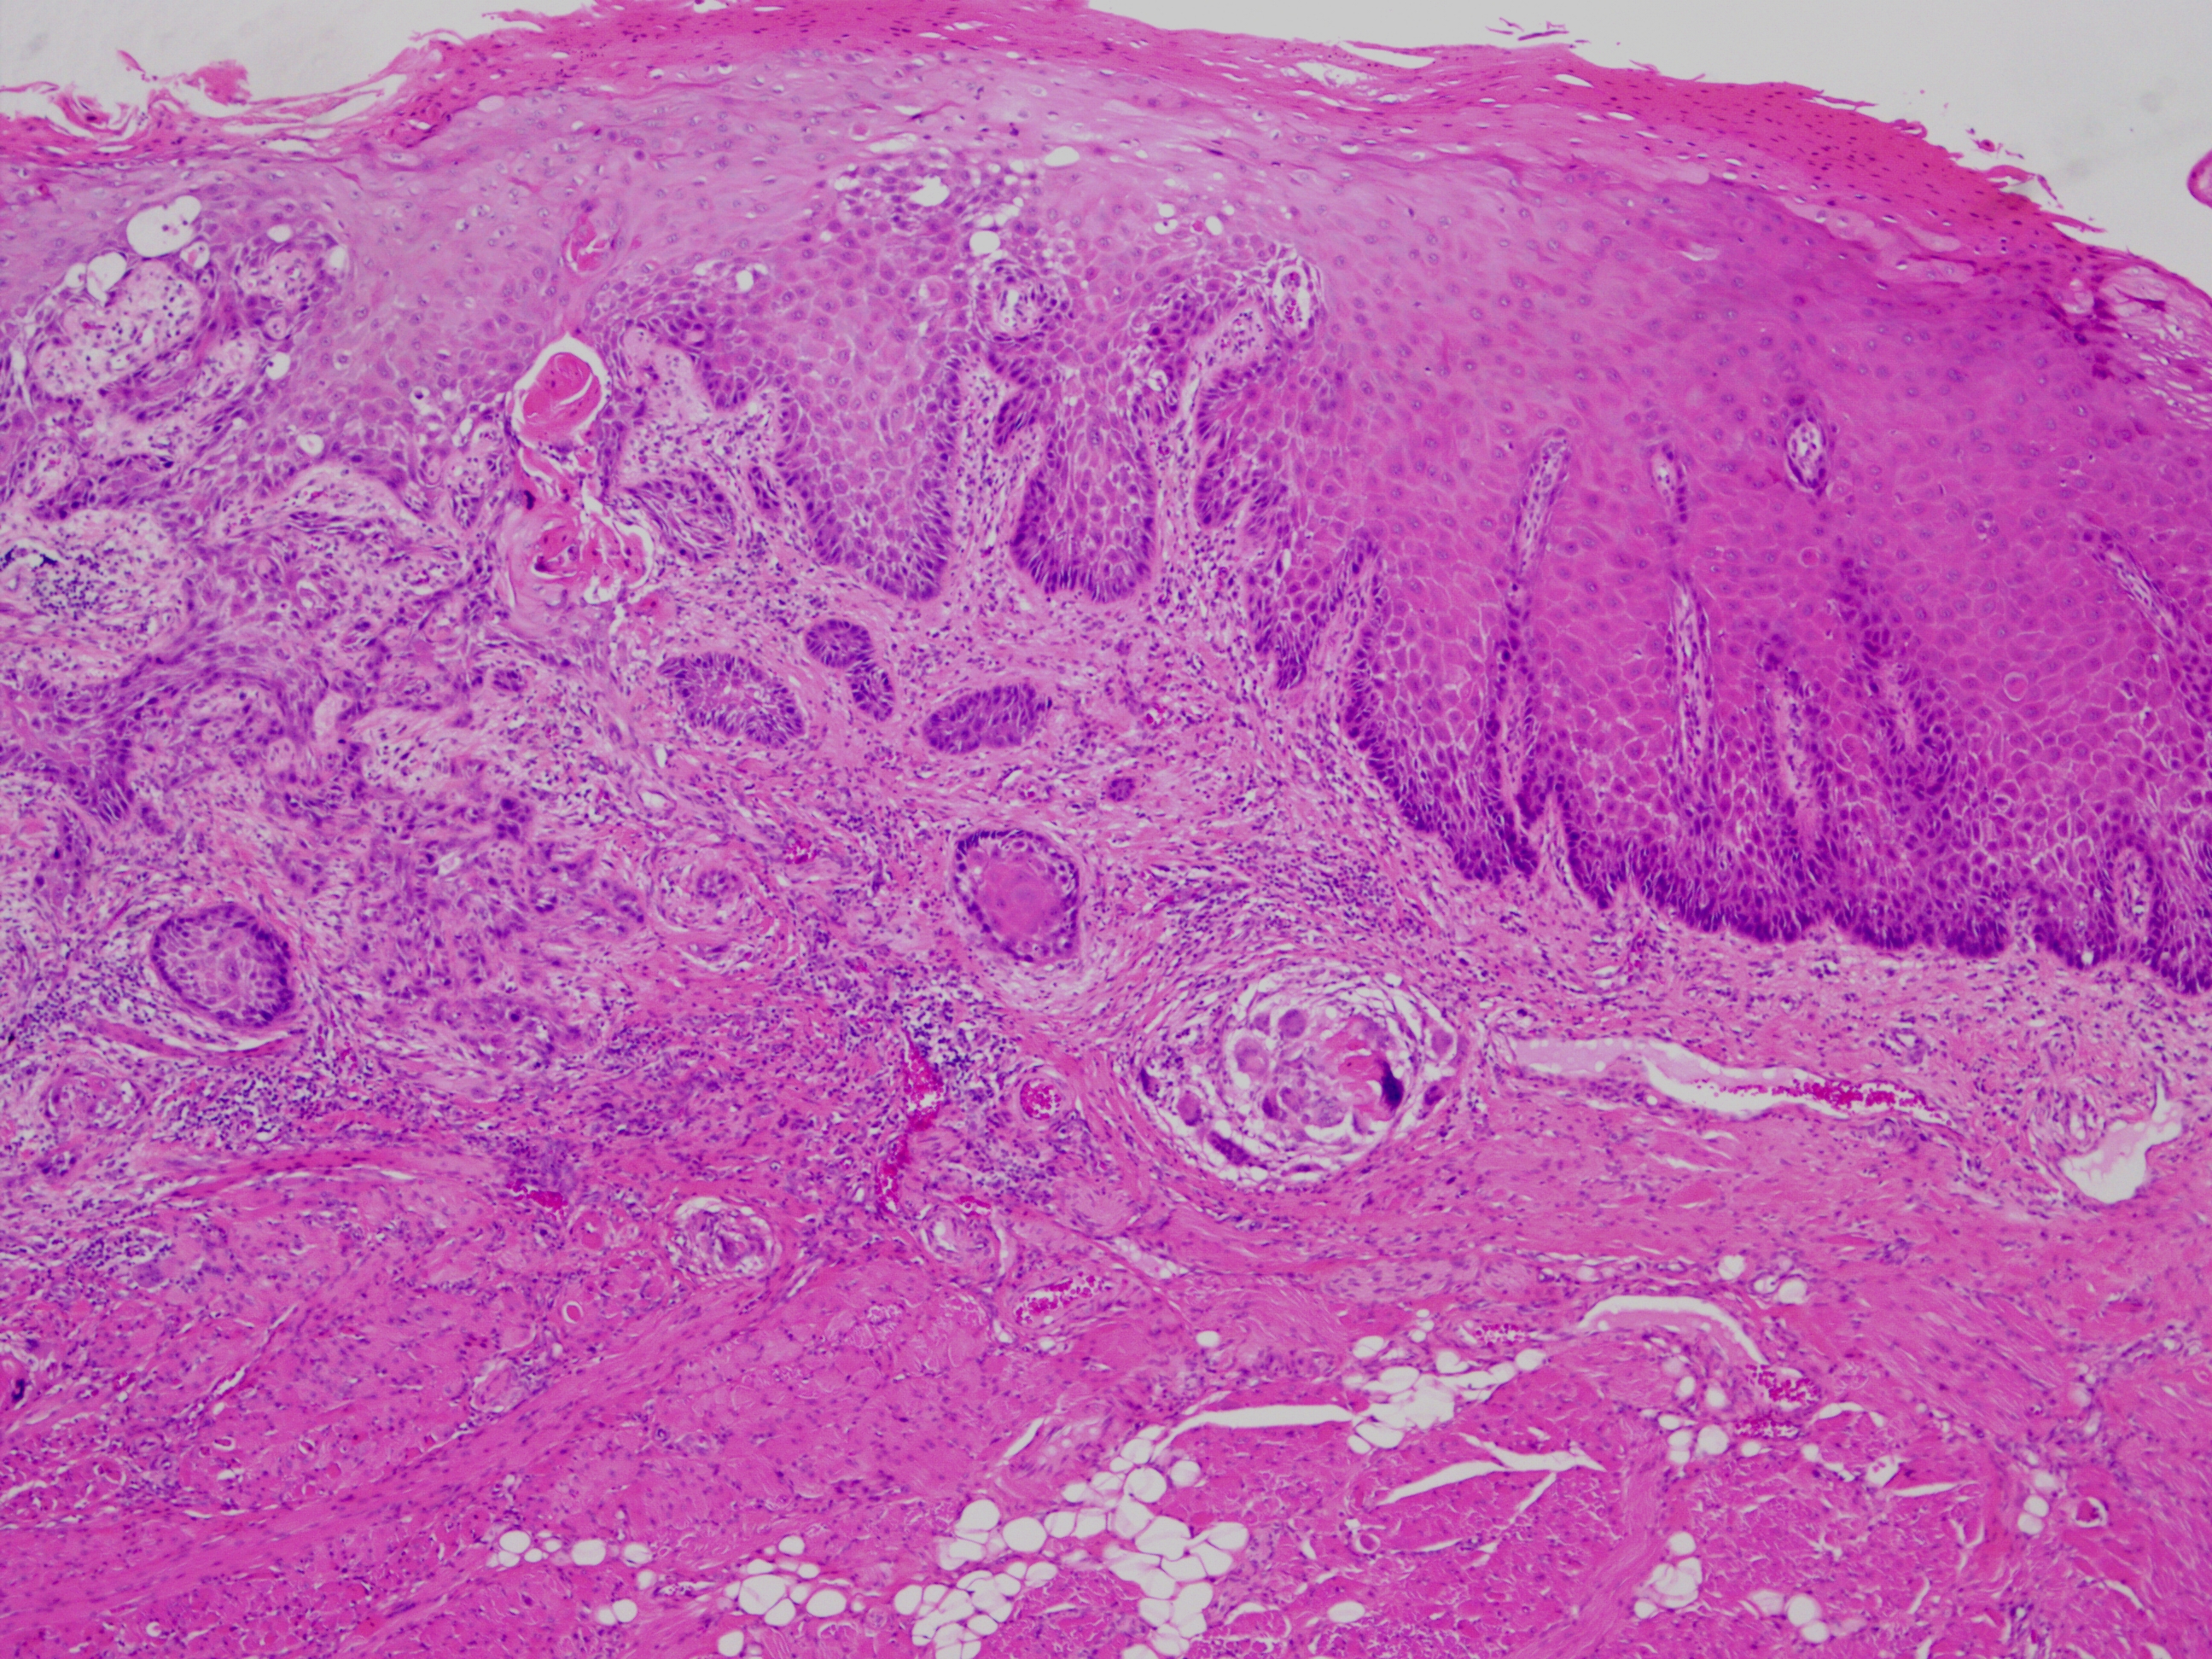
Image 1: H&E stain, 4× objective.
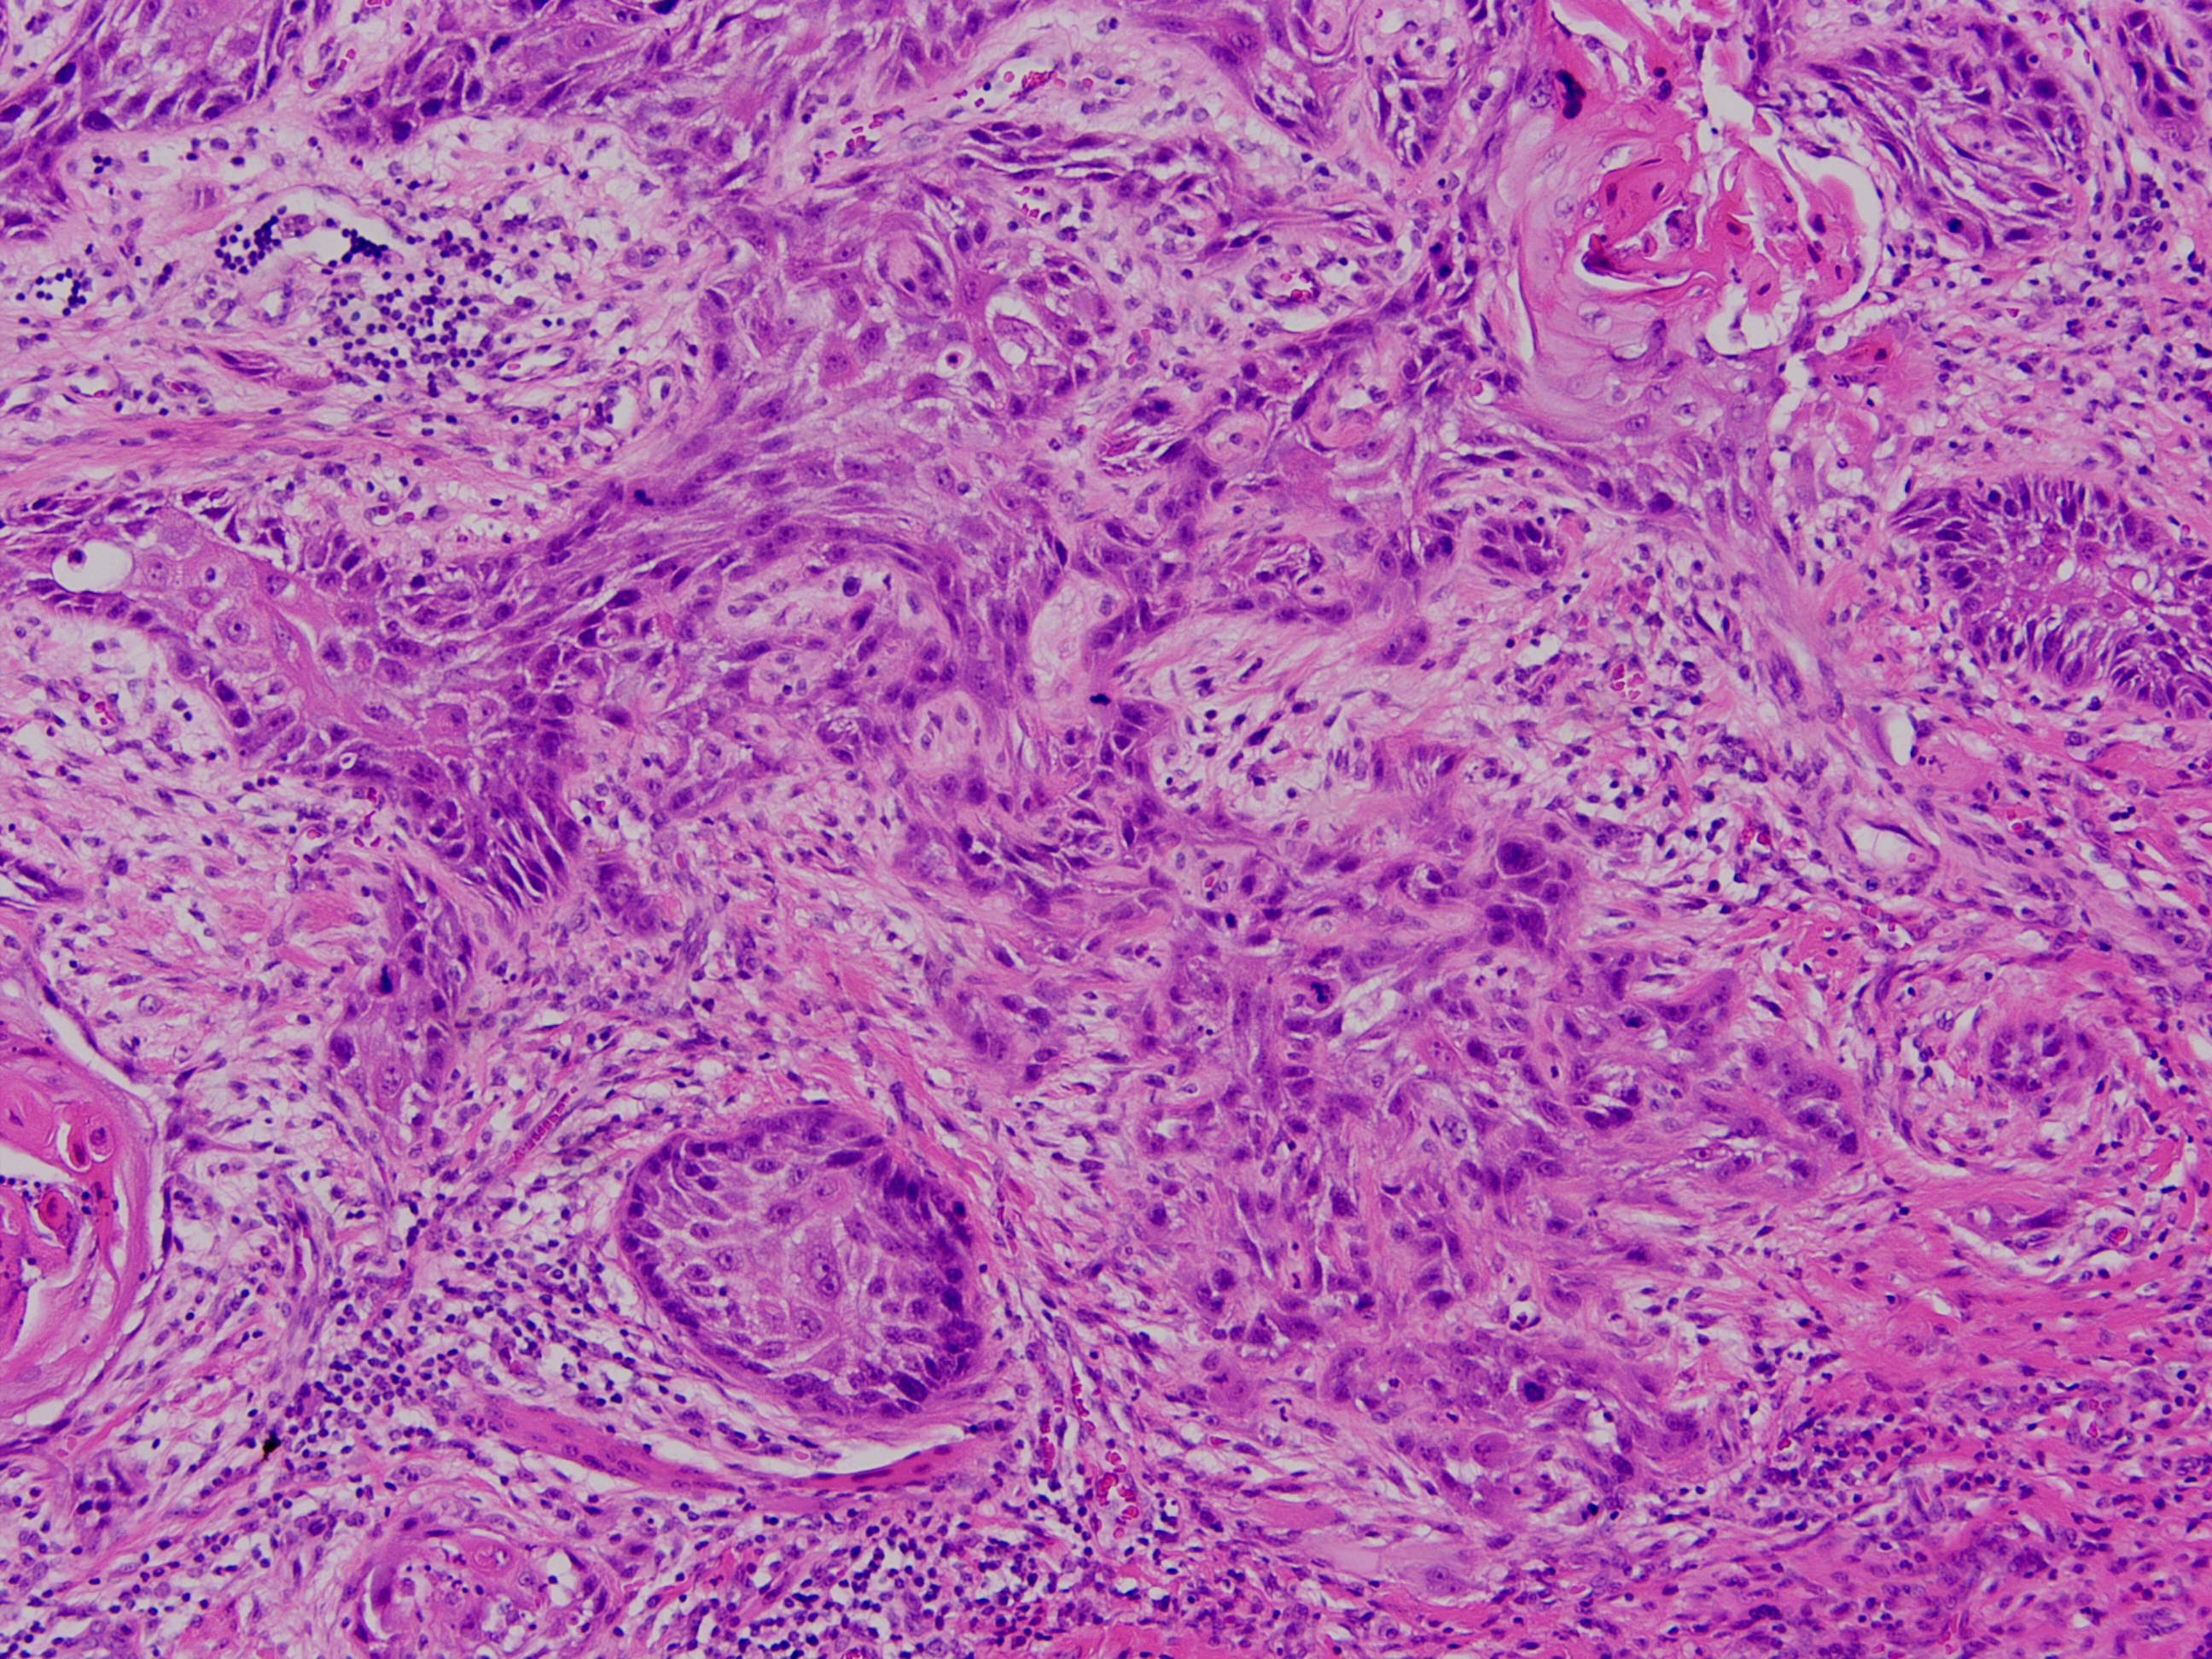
Image 2: H&E stain, 10× objective.
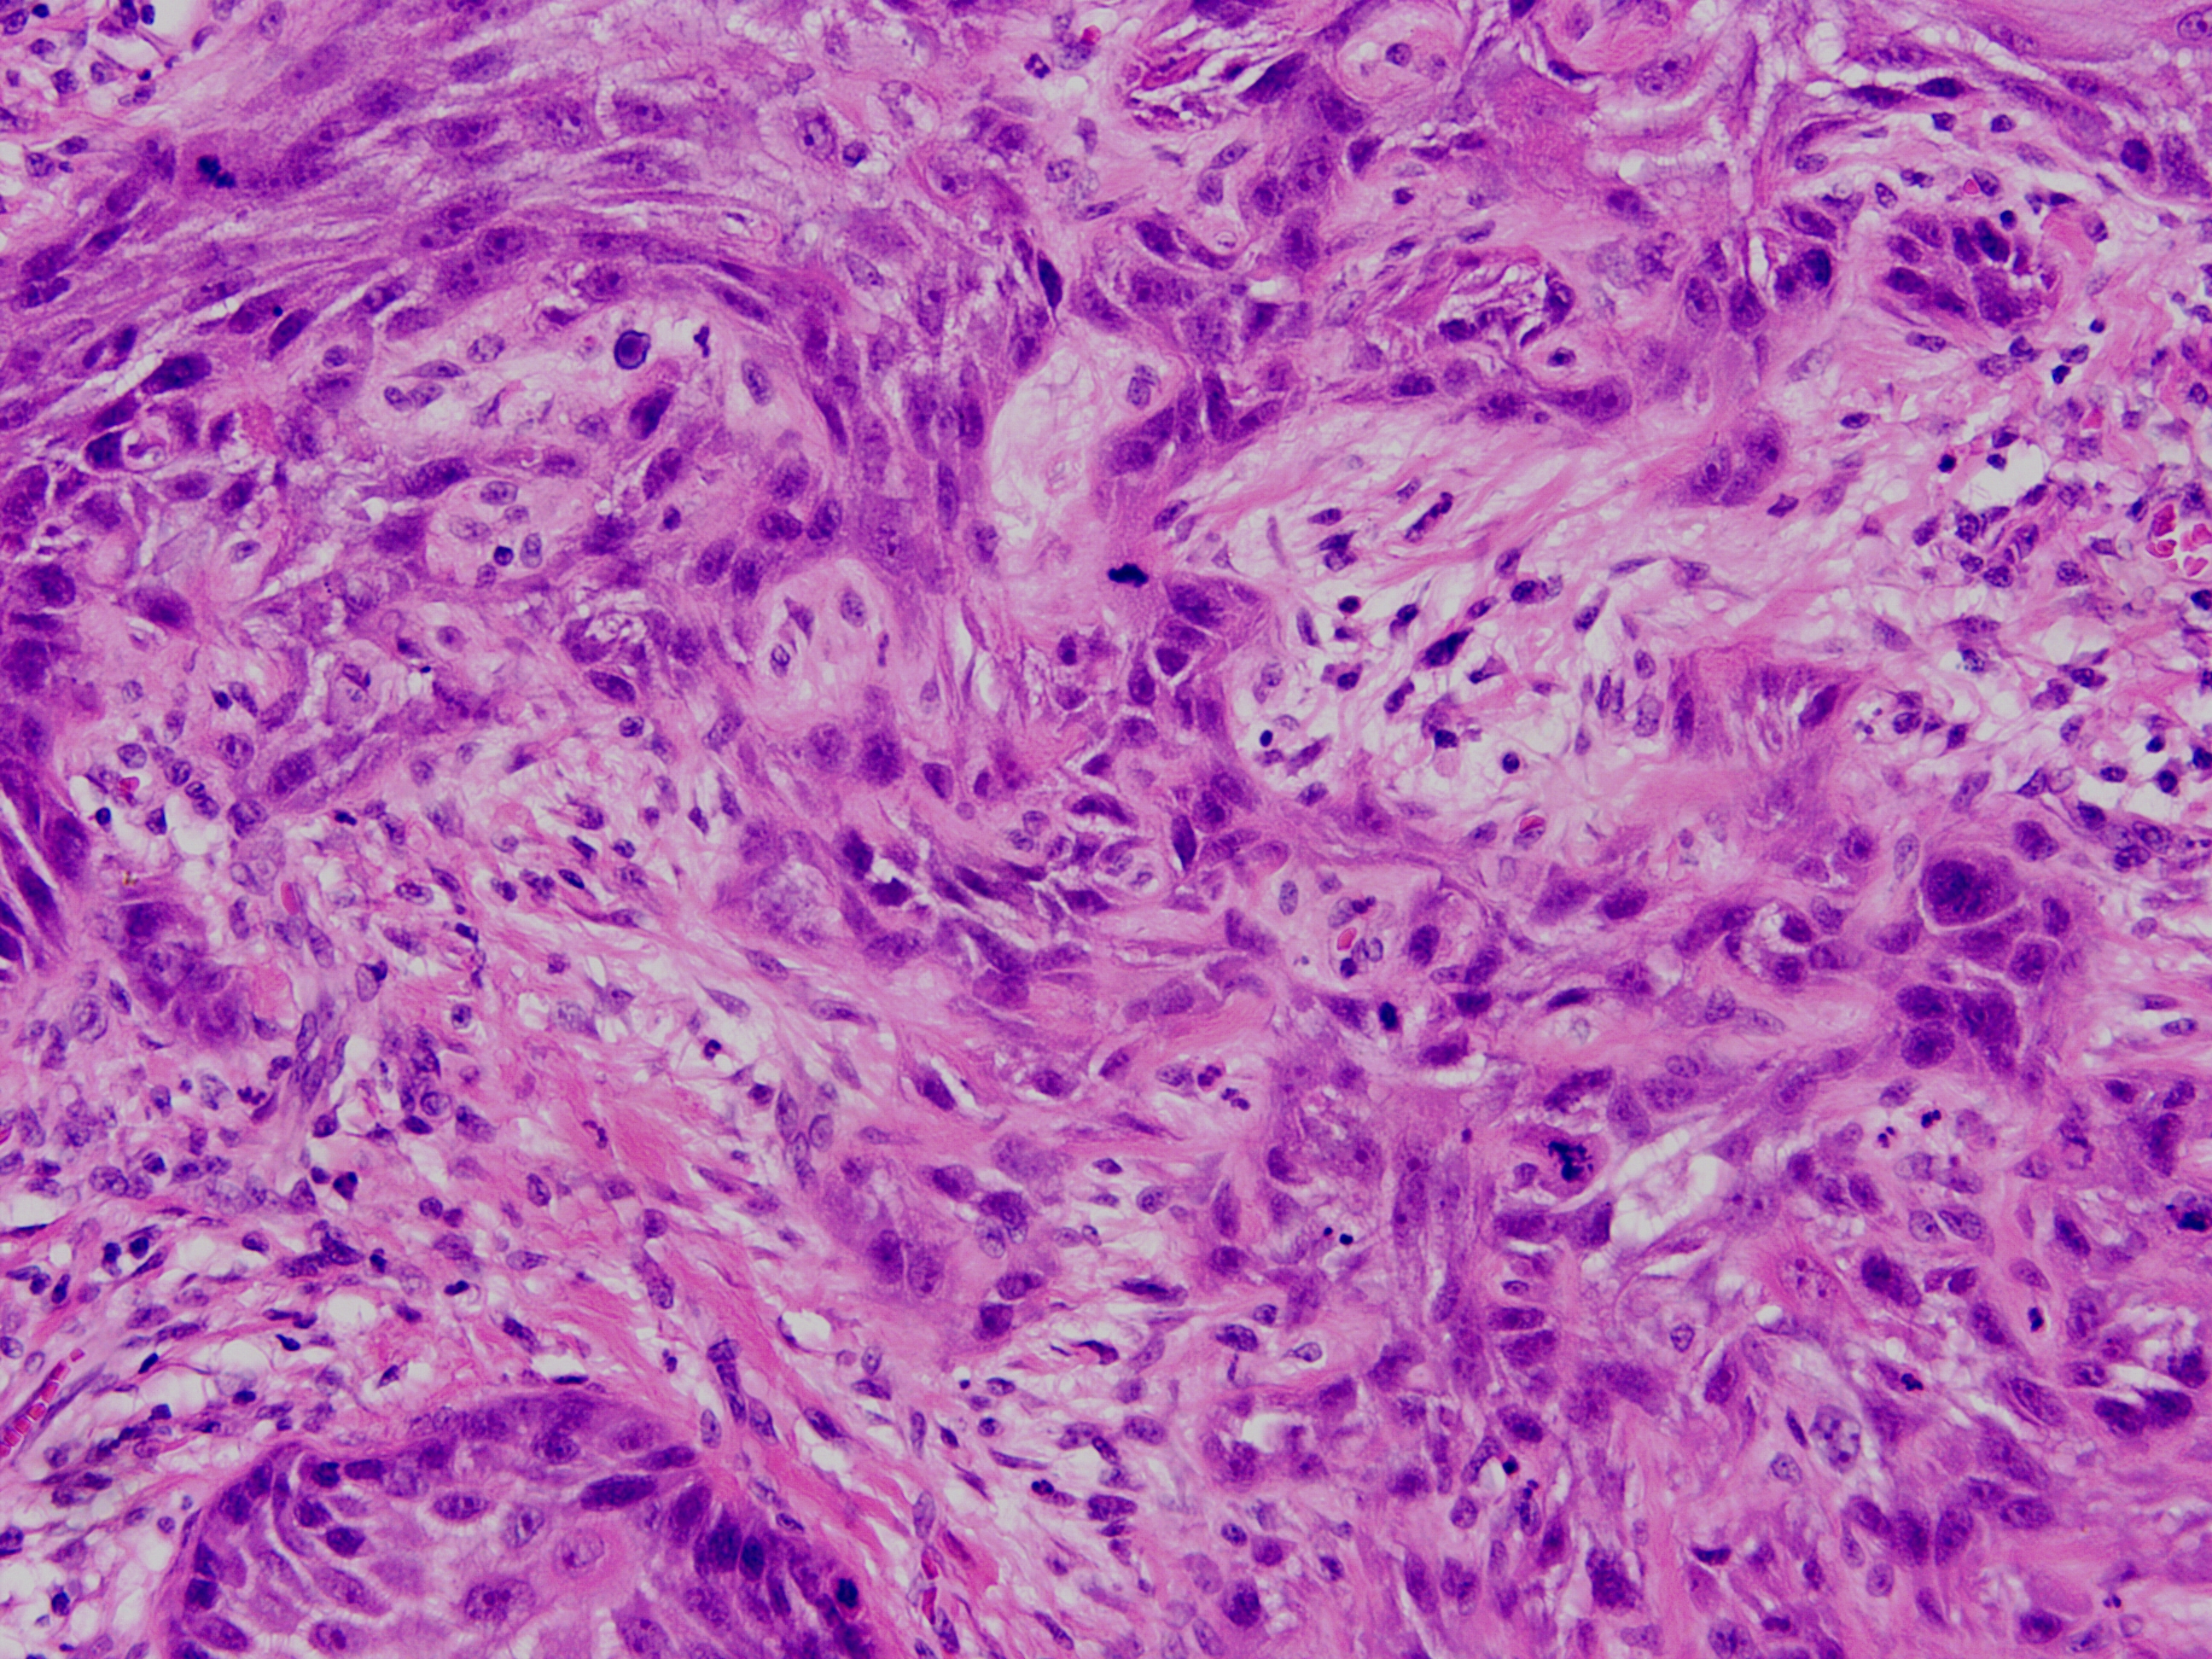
Image 3: H&E stain, 20× objective.
H&E-stained tissue from a patient who had surgery for a lesion of the tongue. The photos show the lesion.
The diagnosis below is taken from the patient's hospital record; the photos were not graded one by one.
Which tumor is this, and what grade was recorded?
Squamous cell carcinoma, moderately differentiated.